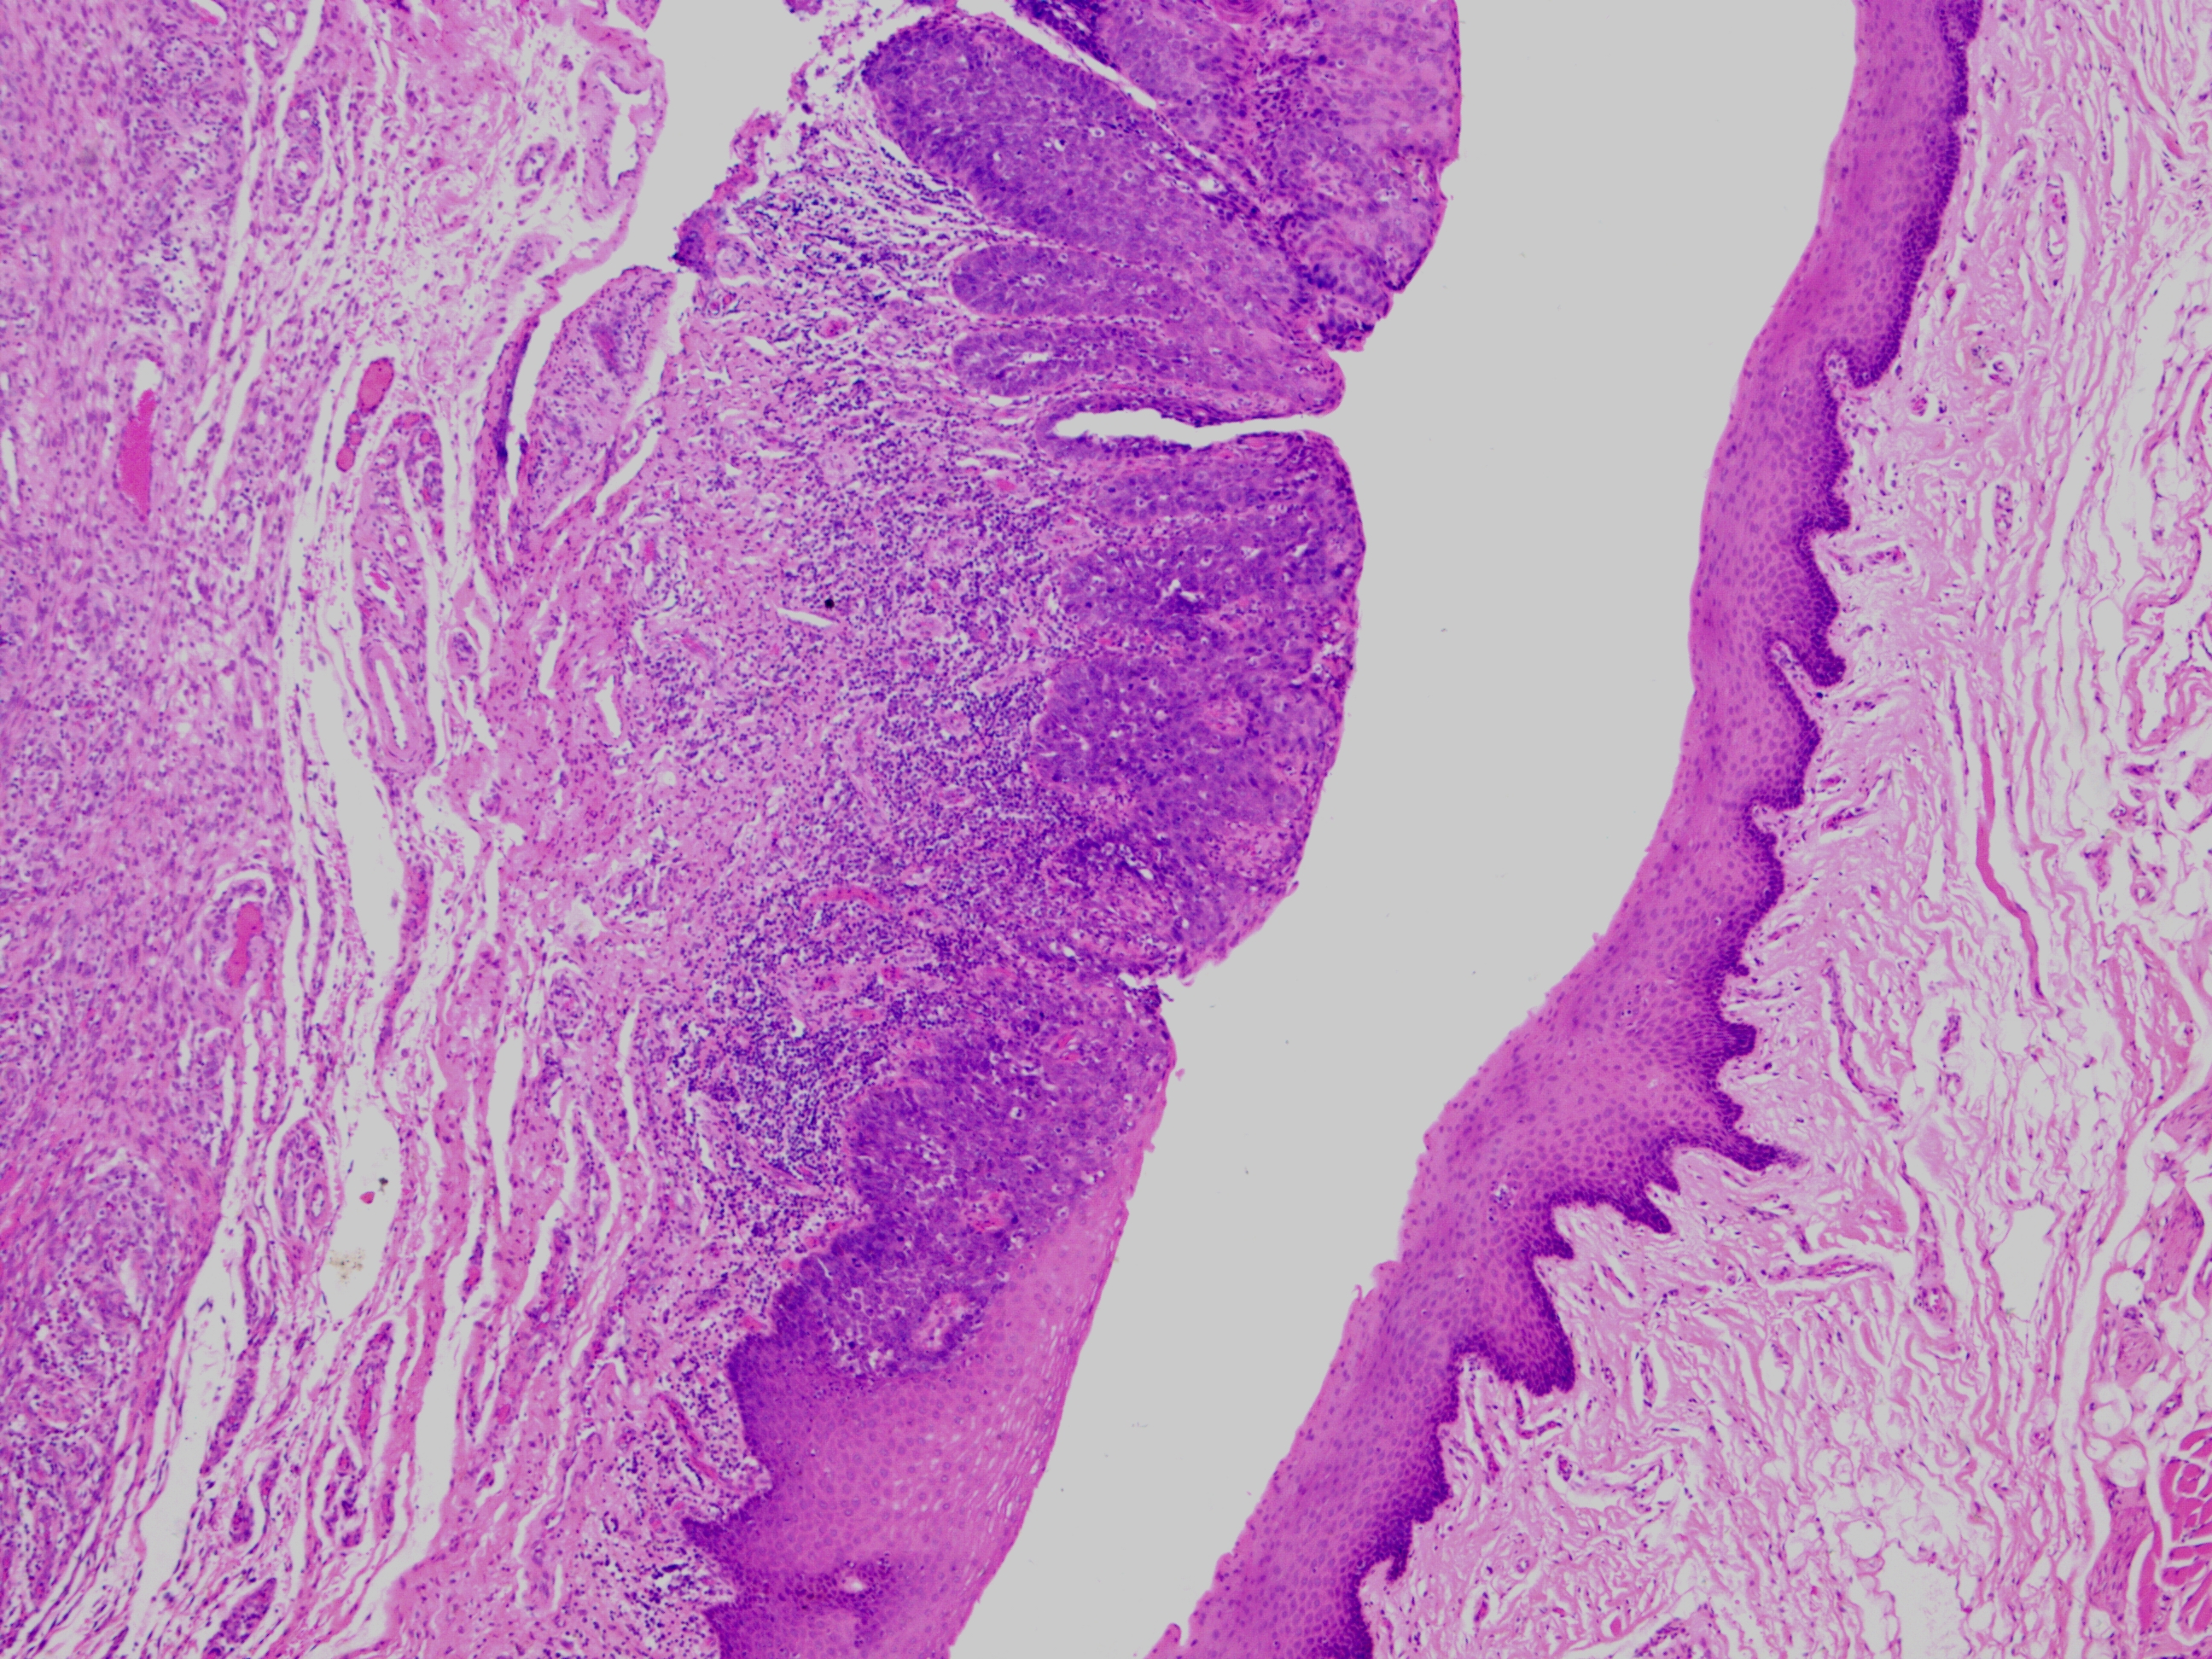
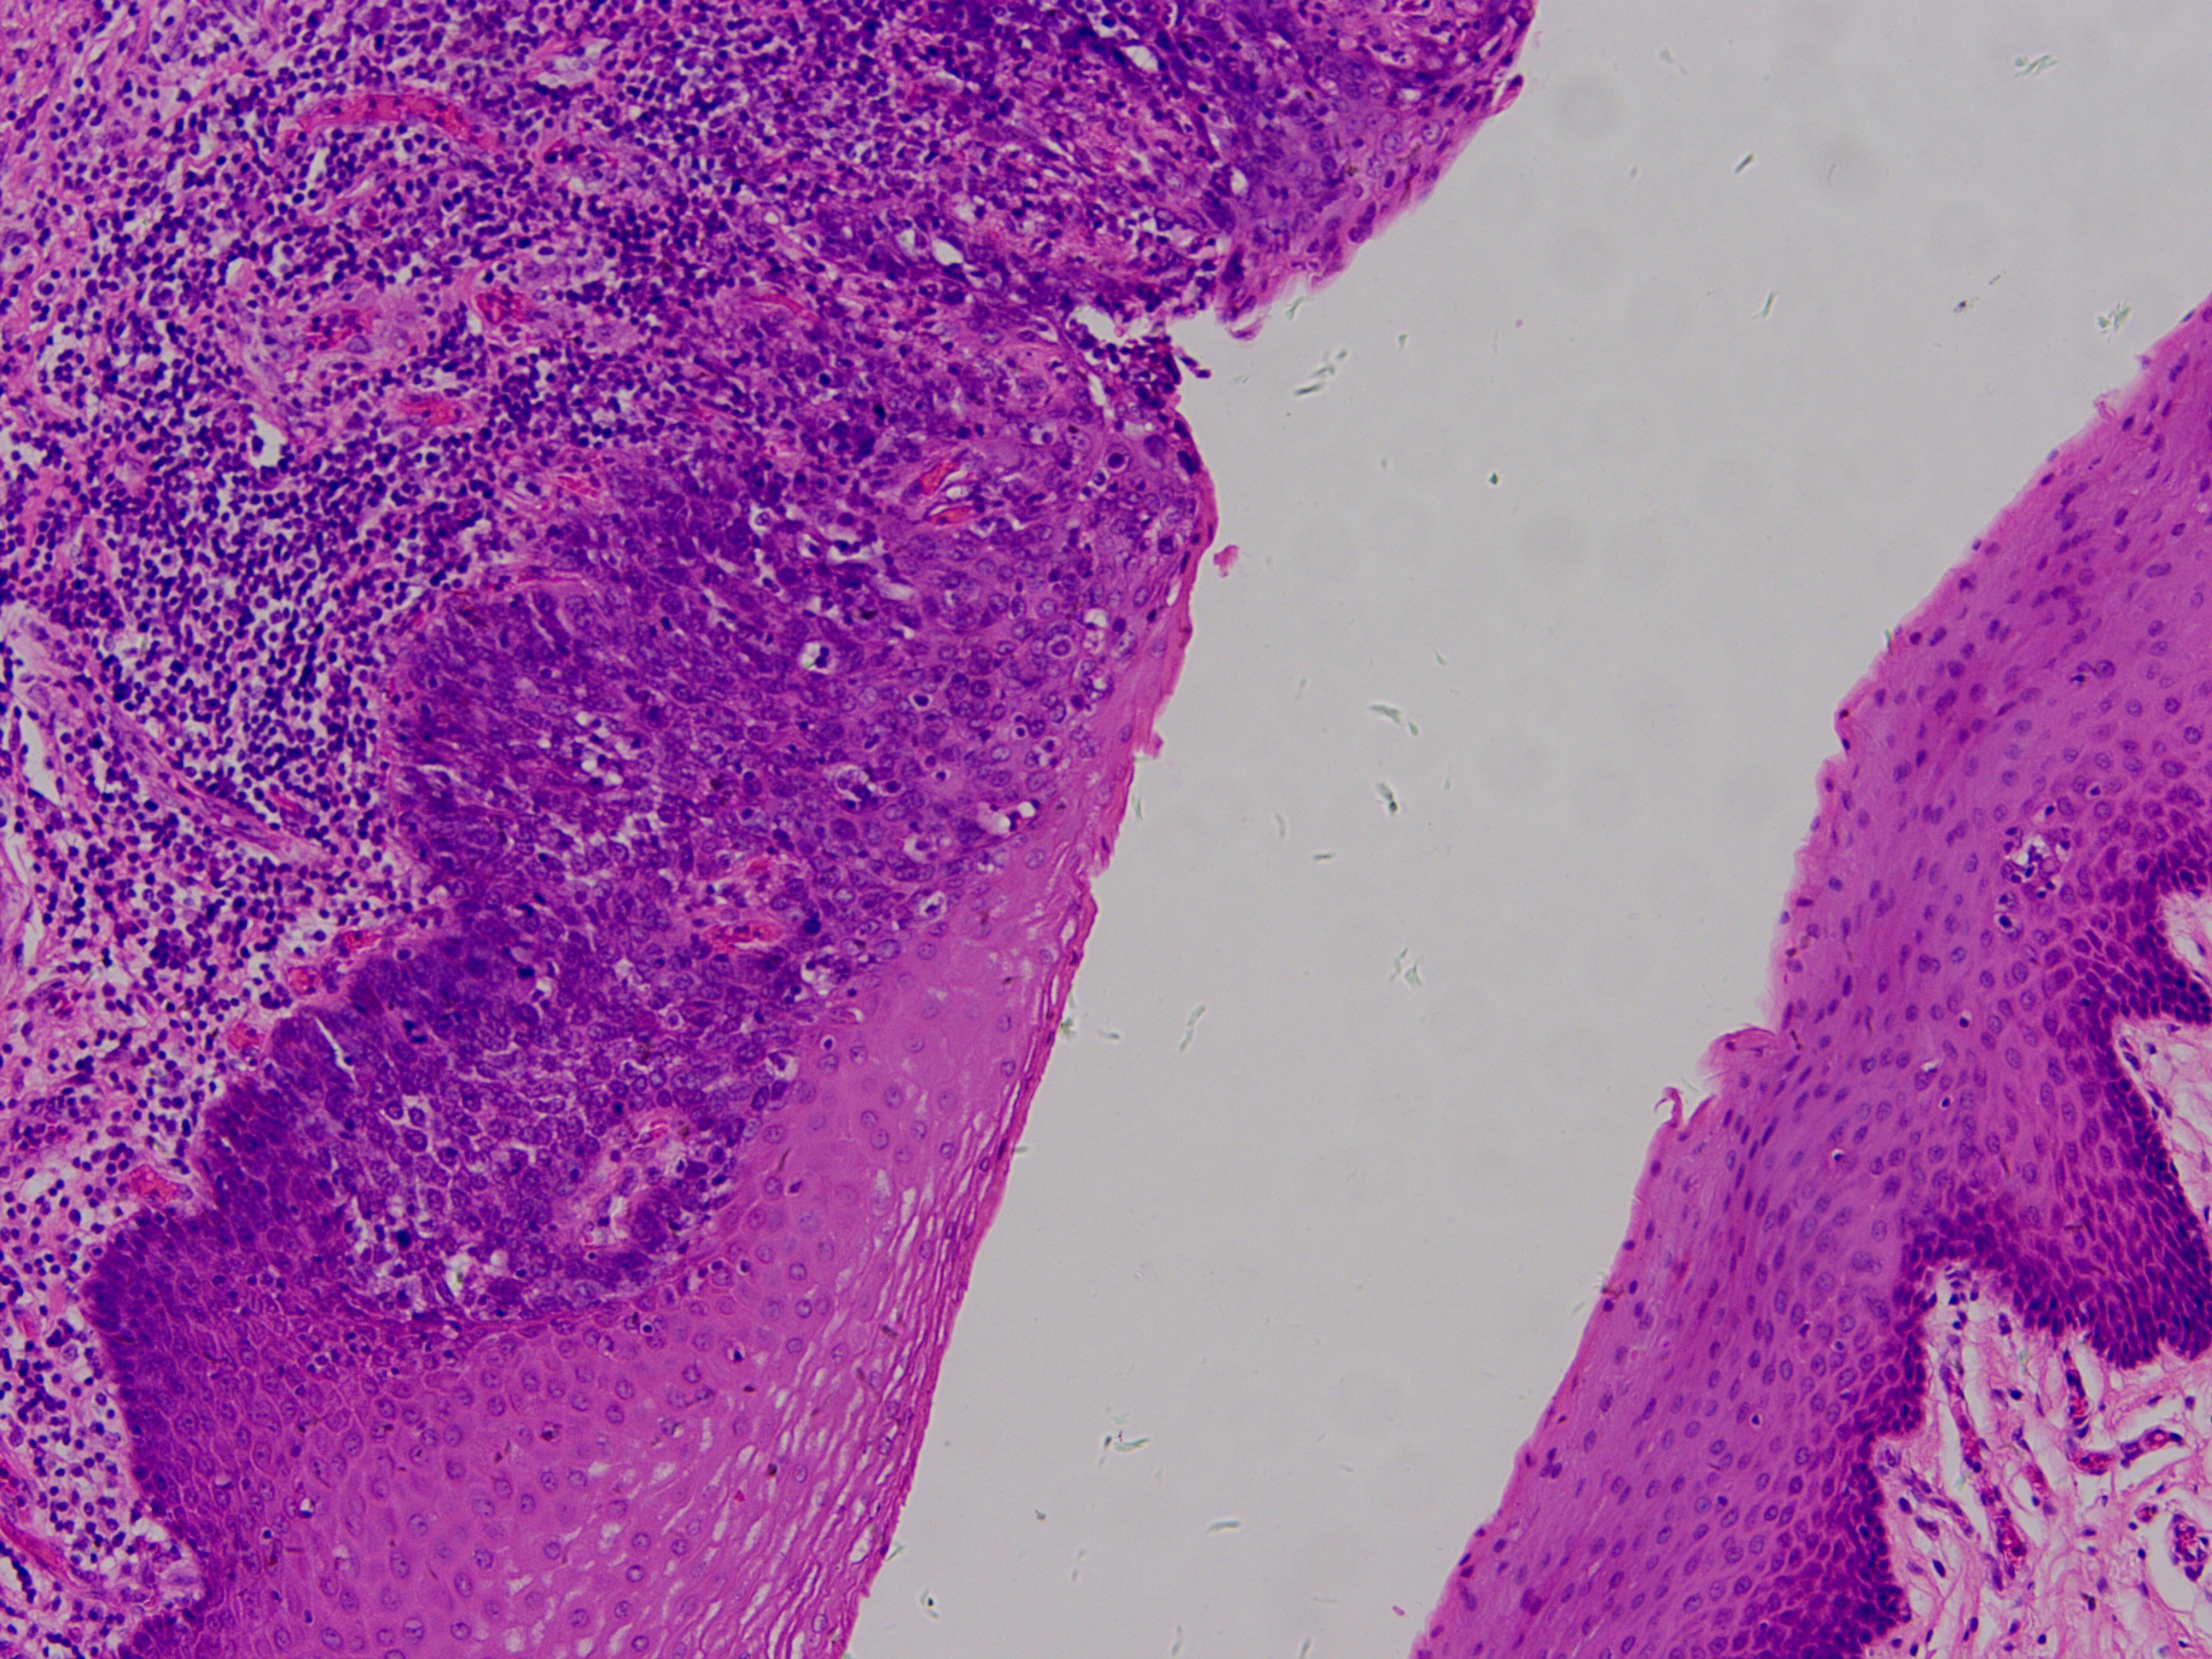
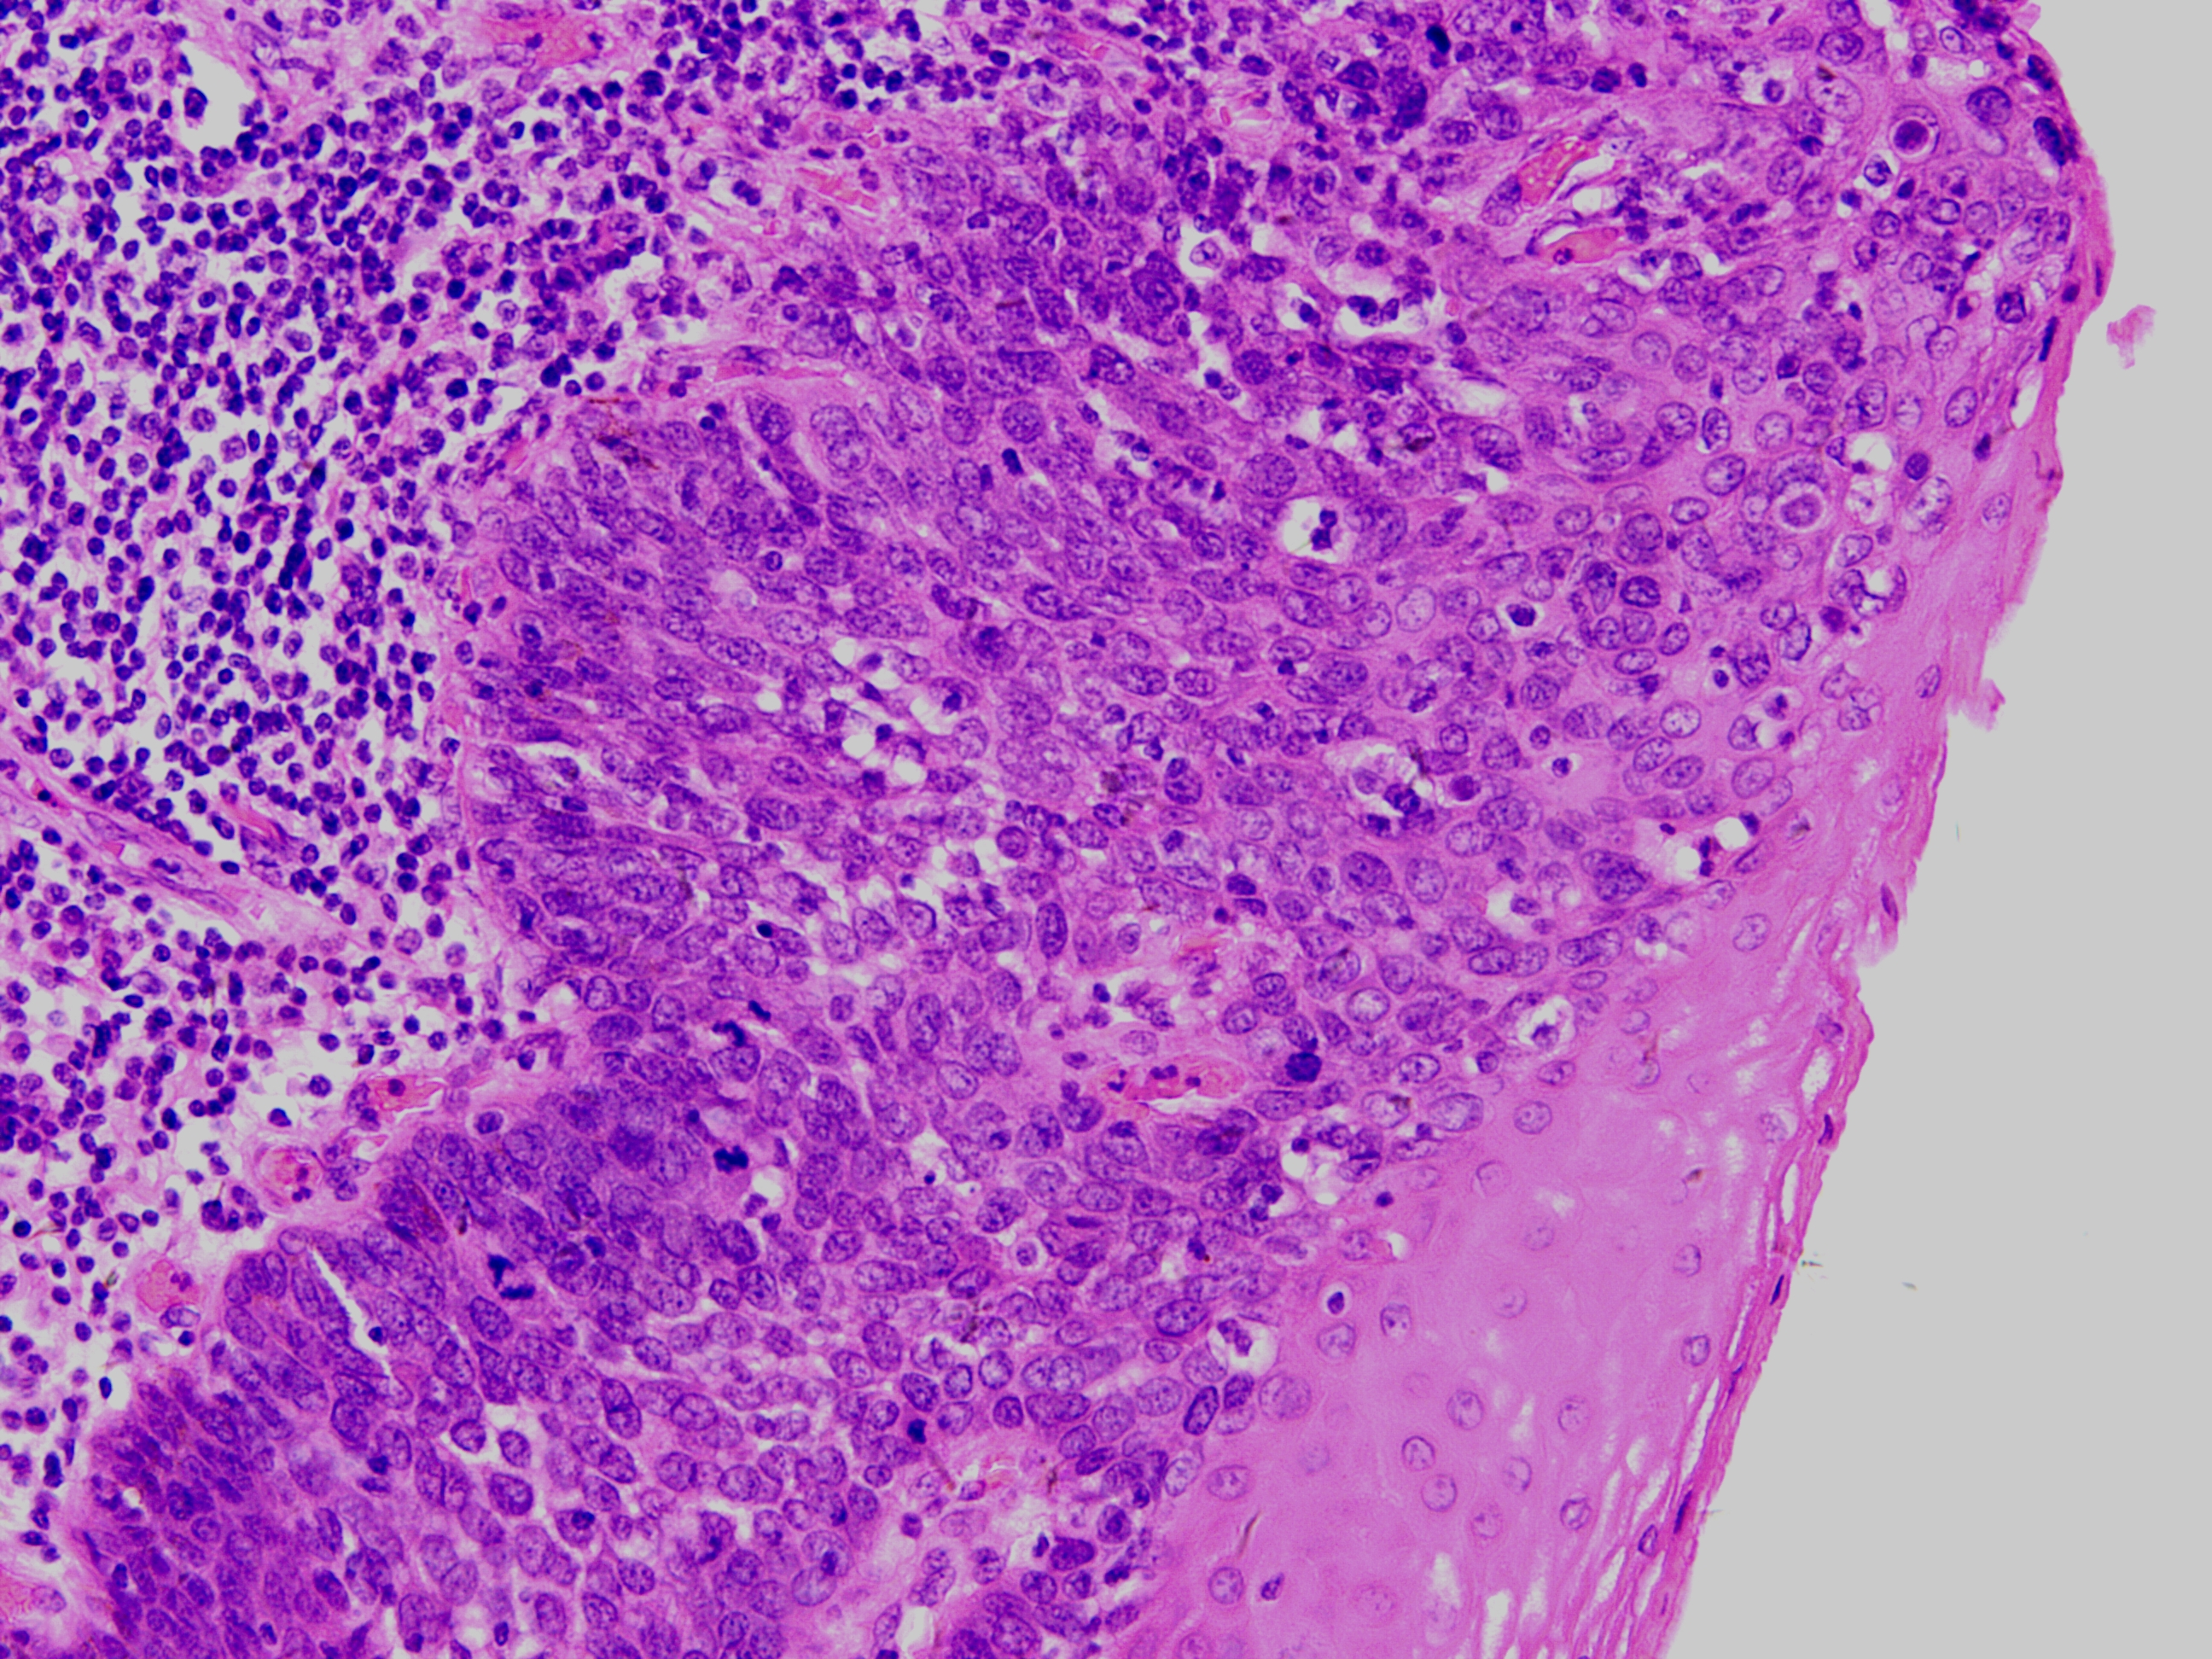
Hematoxylin and eosin section from the inner cheek, with the tumor photographed through the microscope at ×40, ×100 and ×200, in that order.
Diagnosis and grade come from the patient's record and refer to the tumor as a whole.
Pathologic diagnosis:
Oral squamous cell carcinoma, moderately differentiated.